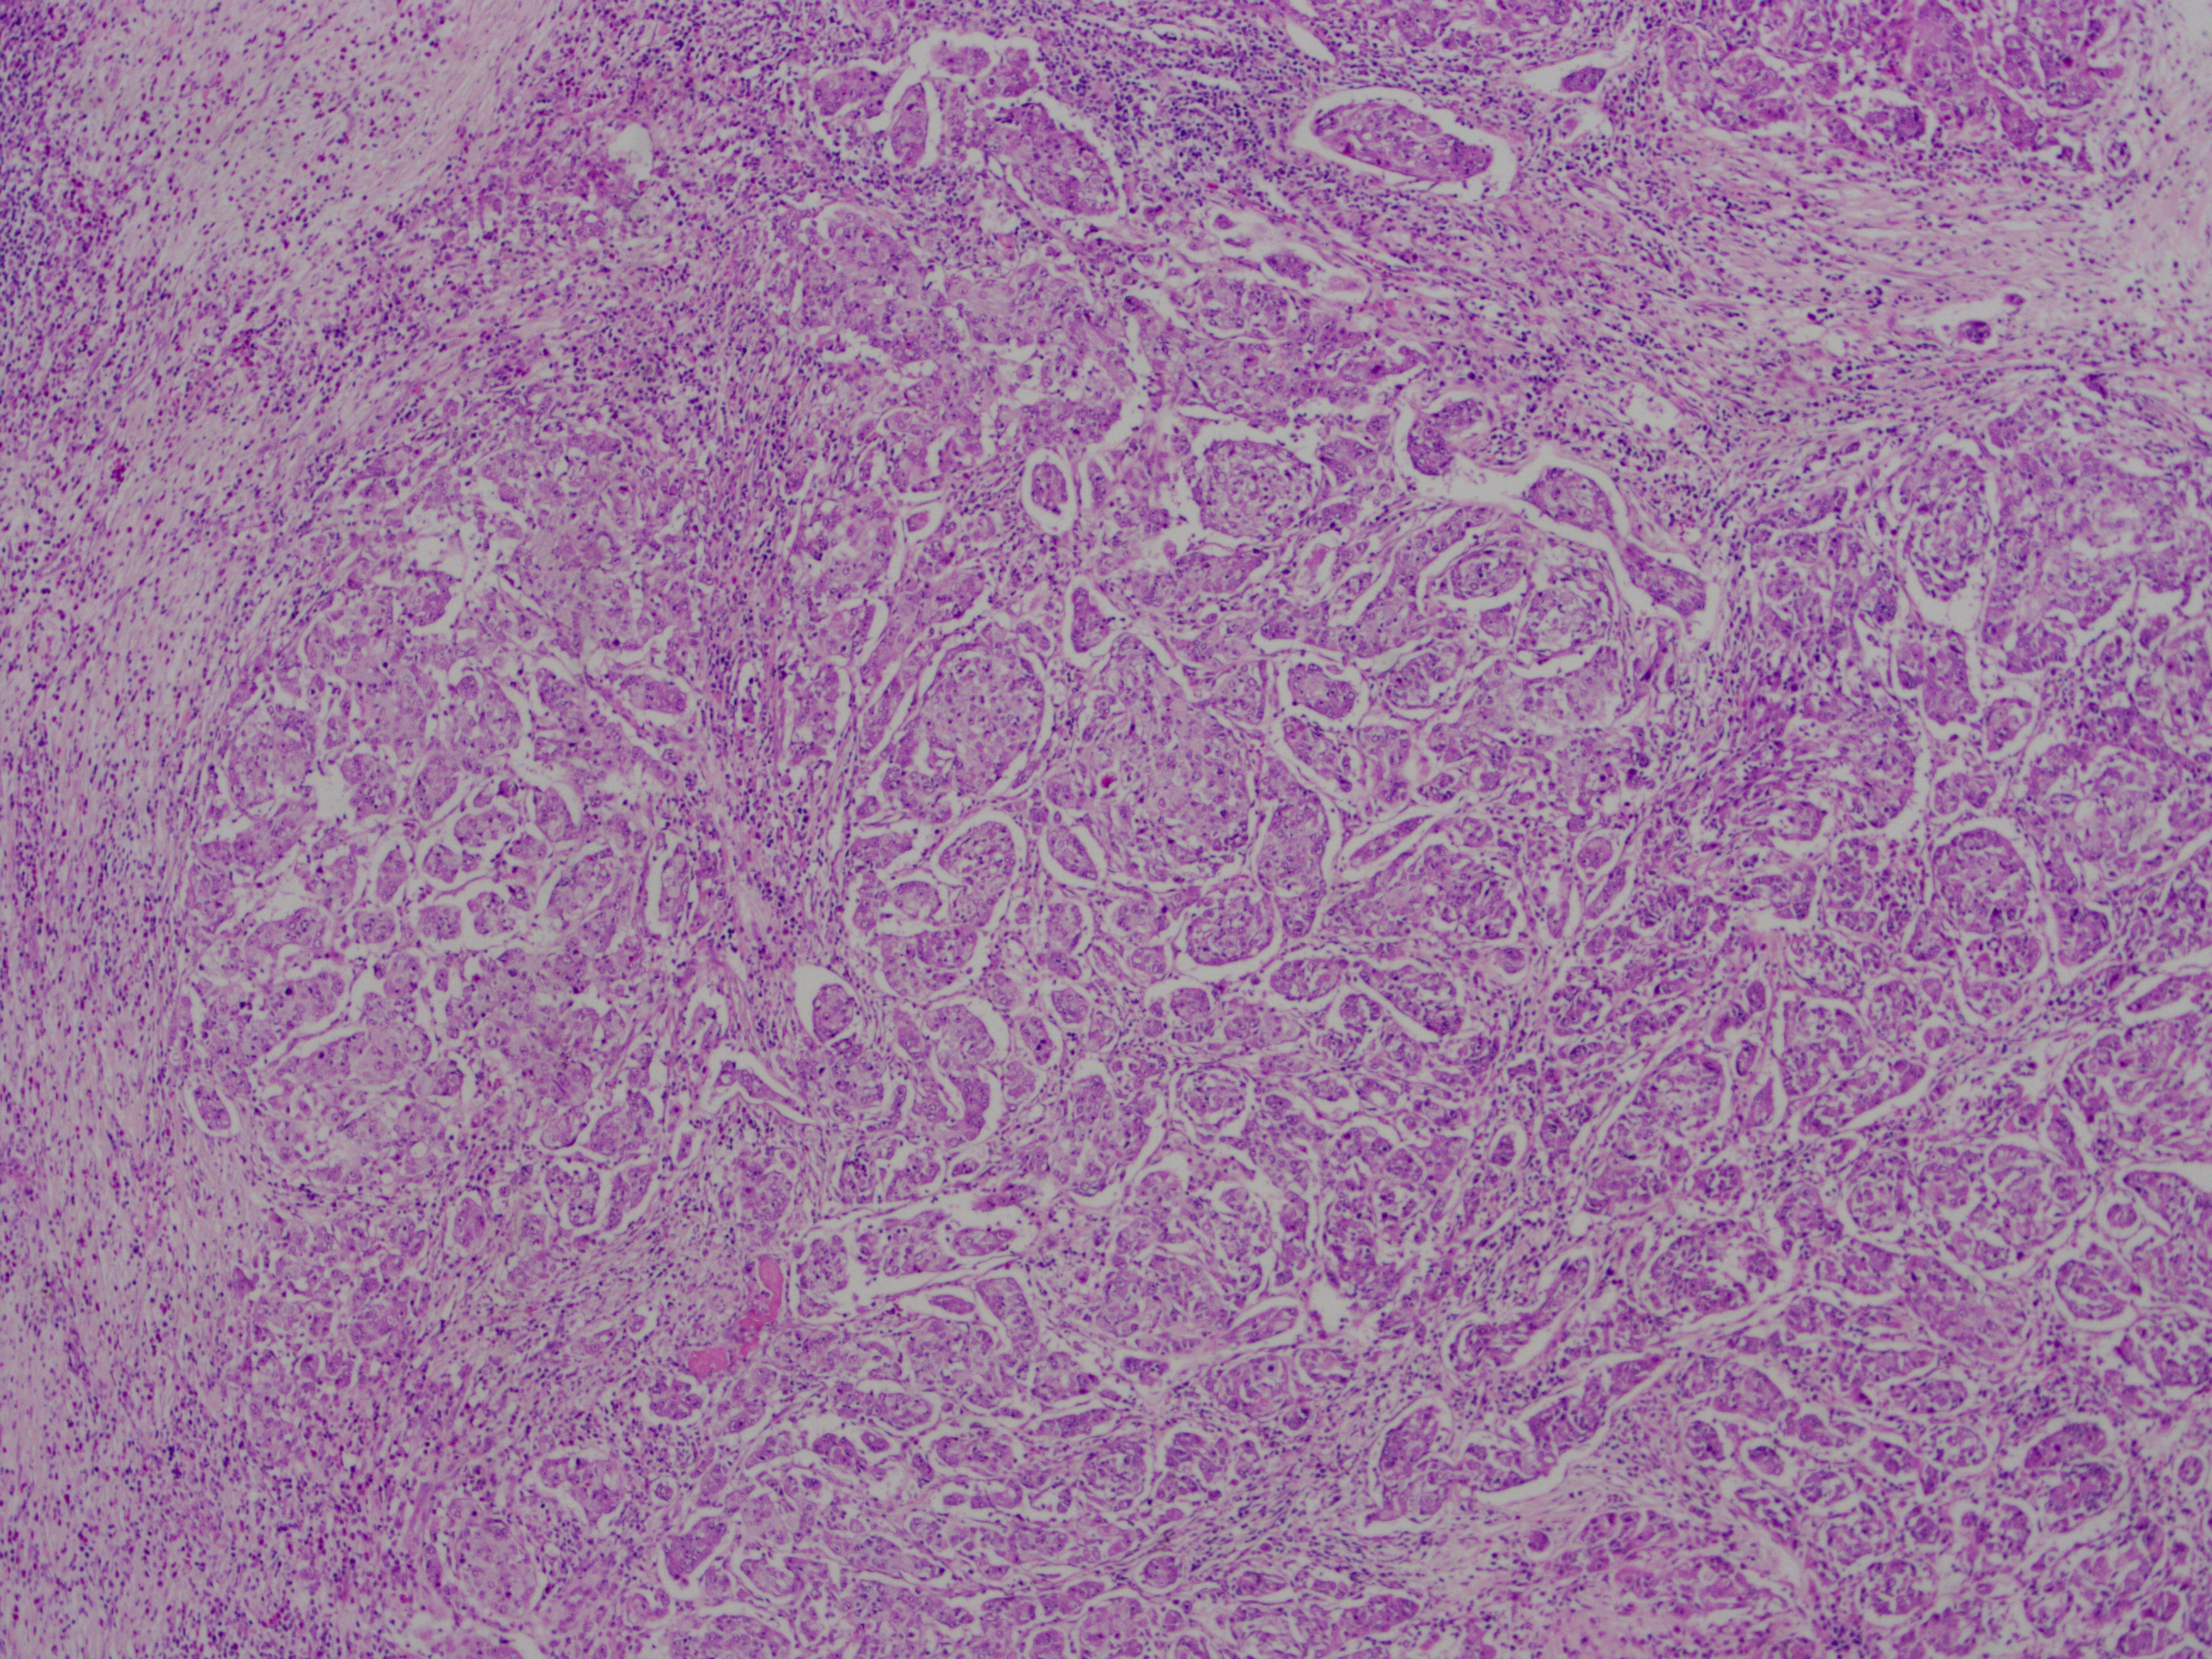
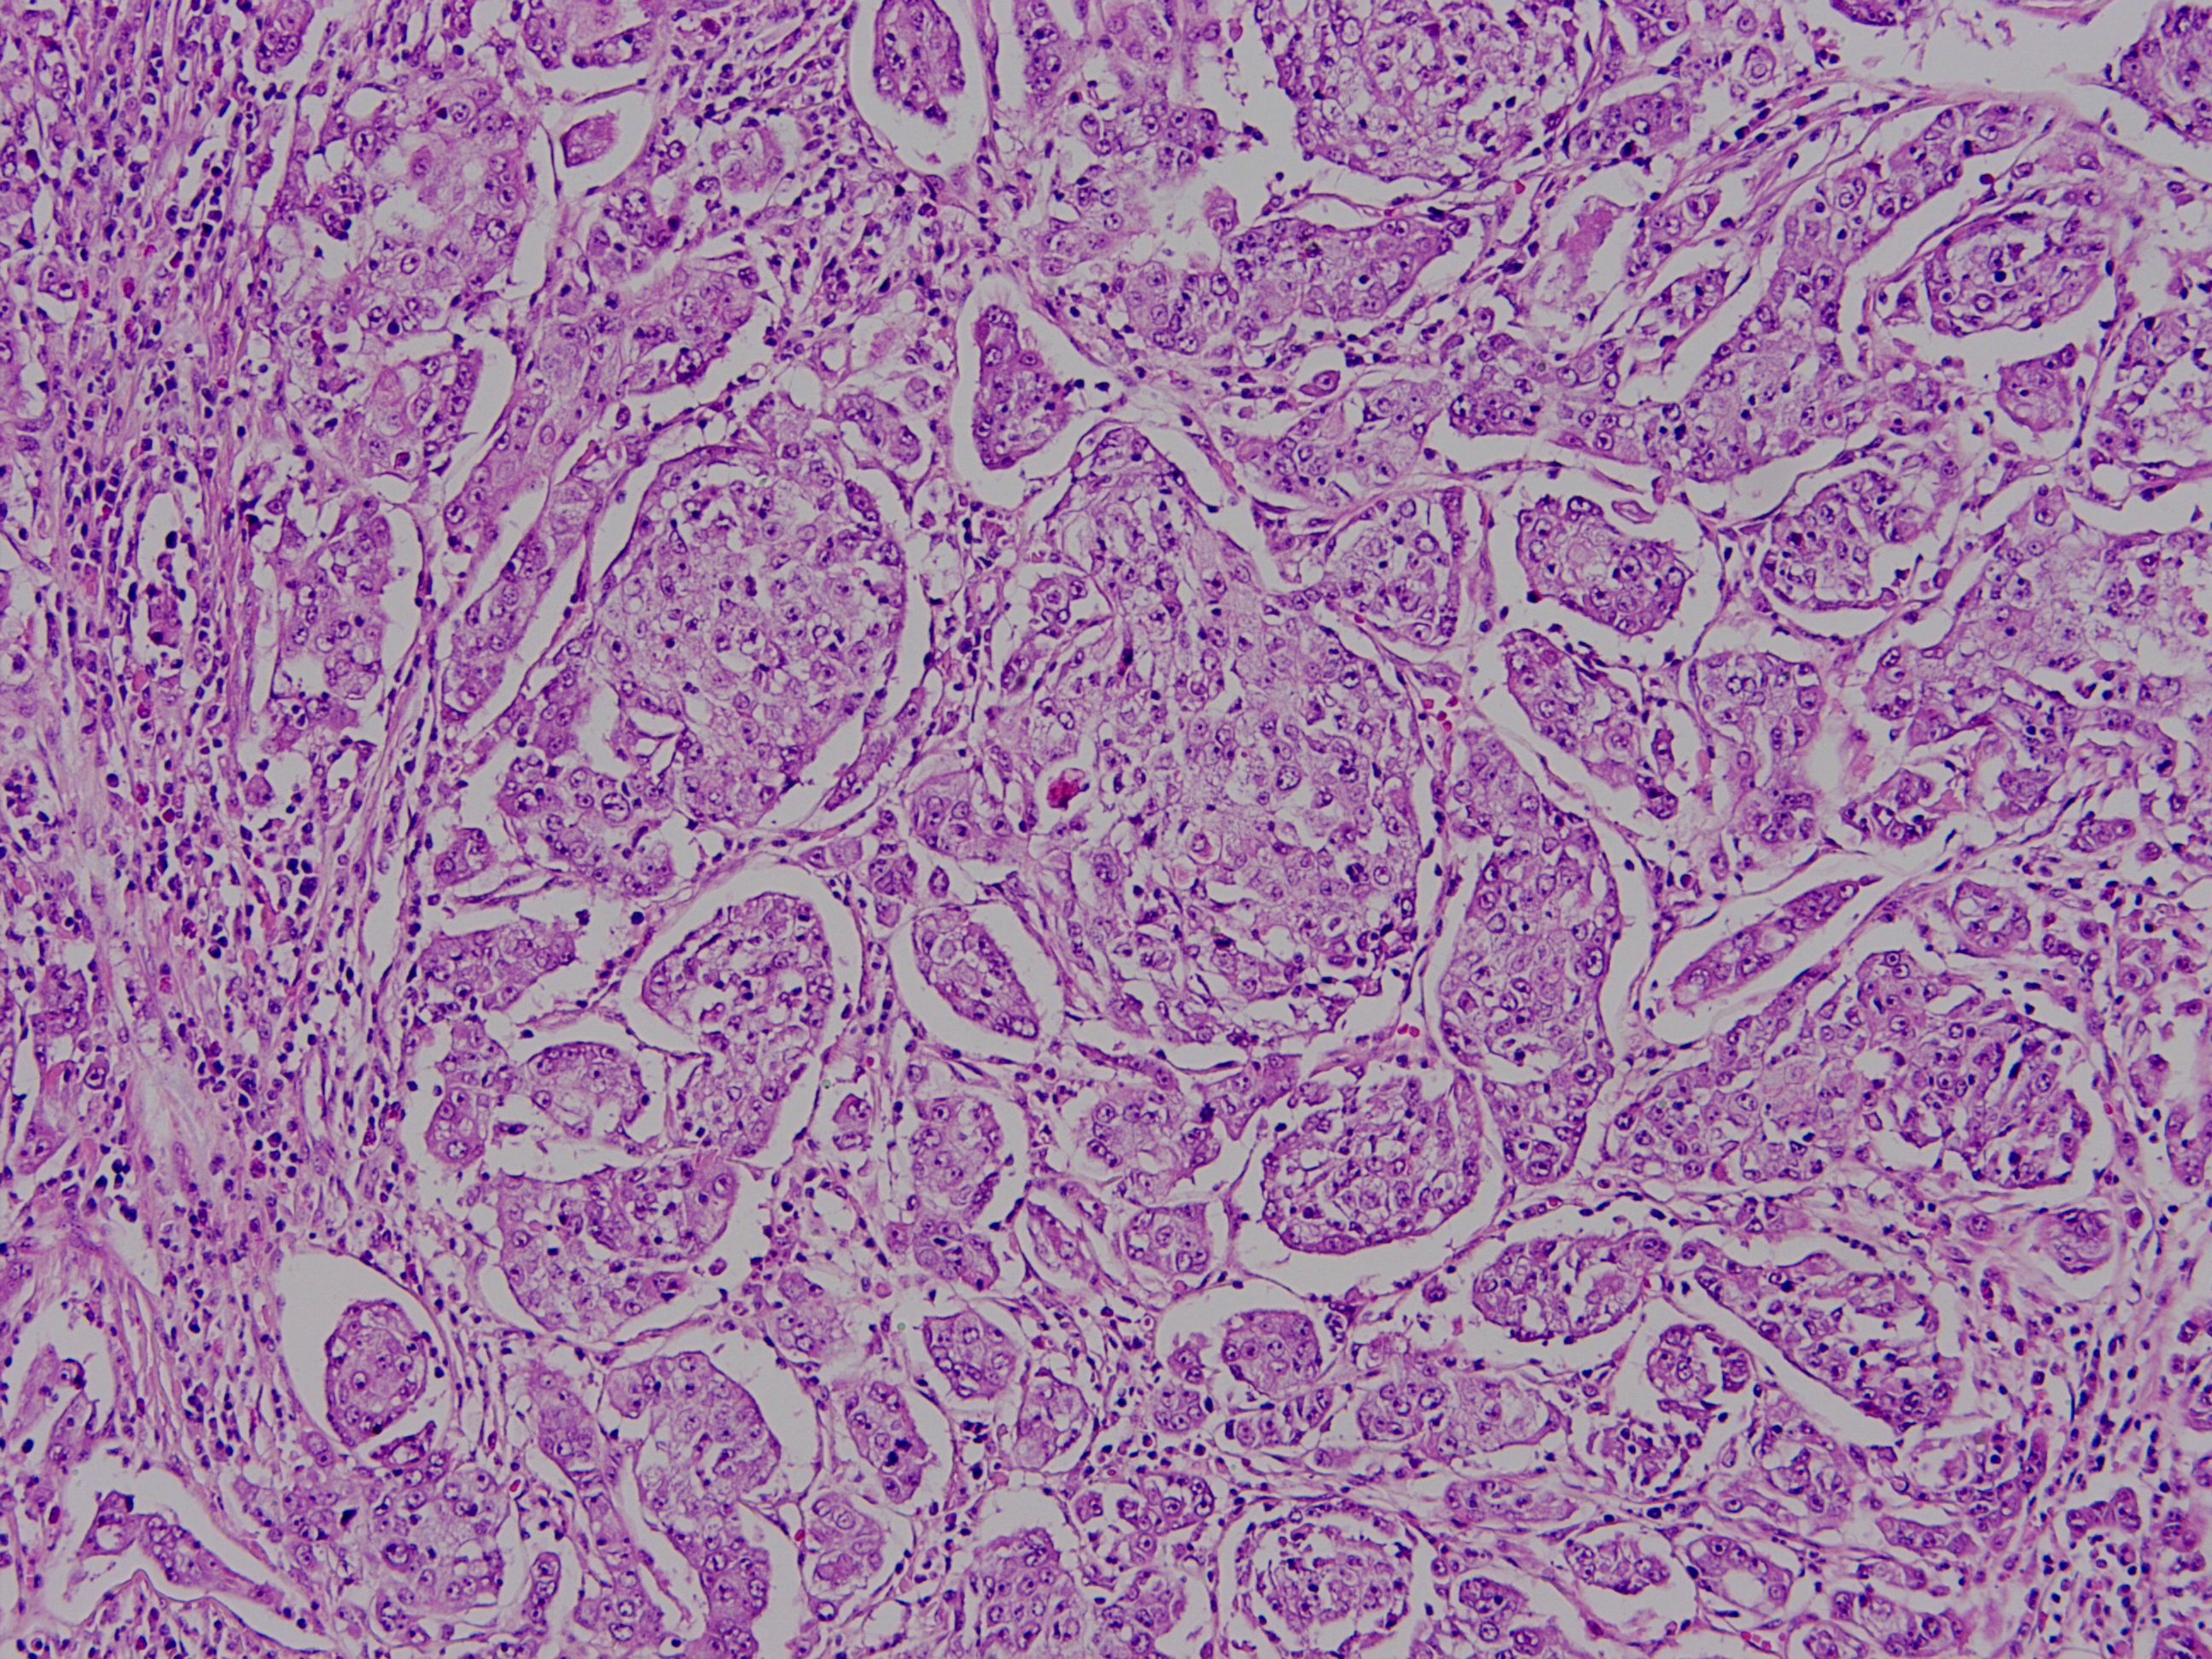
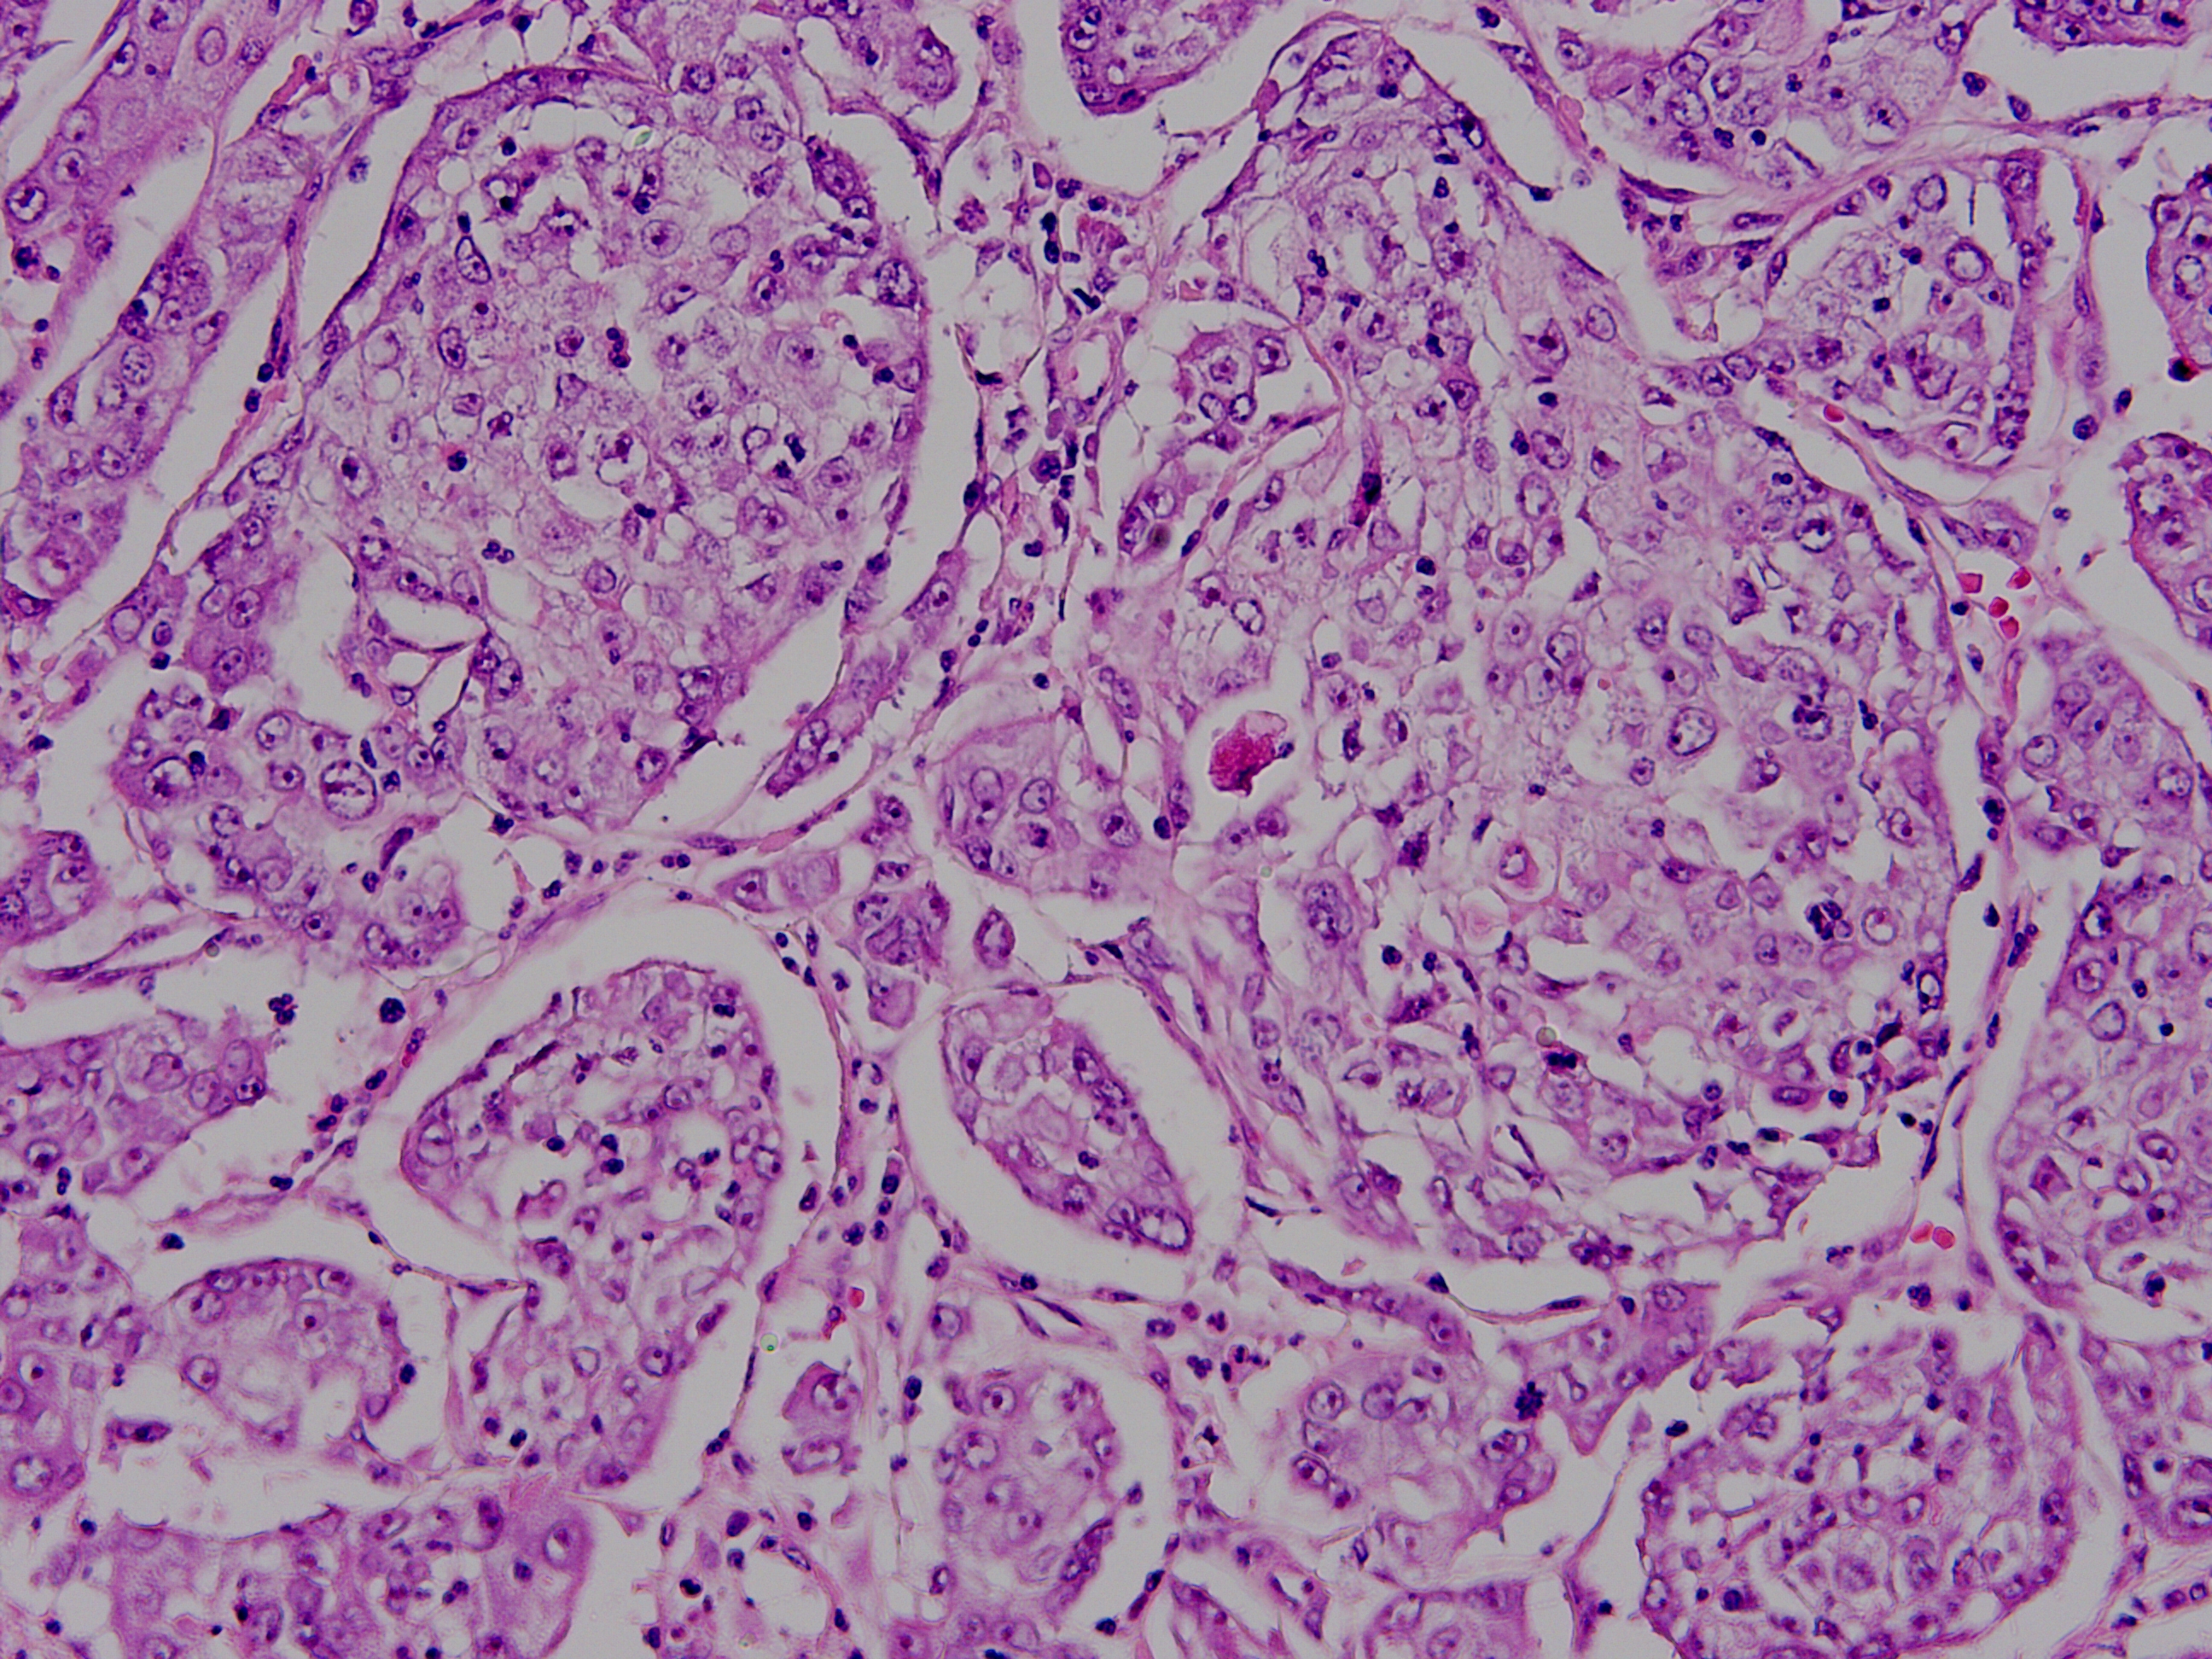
Hematoxylin and eosin section from the gingiva or jaw, with the center of the lesion photographed through the microscope at total magnifications of 40×, 100× and 200×, in that order.
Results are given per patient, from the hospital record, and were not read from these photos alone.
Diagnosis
Squamous cell carcinoma, well differentiated.
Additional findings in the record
The record notes lymph node metastasis. The record does not list perineural invasion or vascular invasion. The surgical margin was negative.